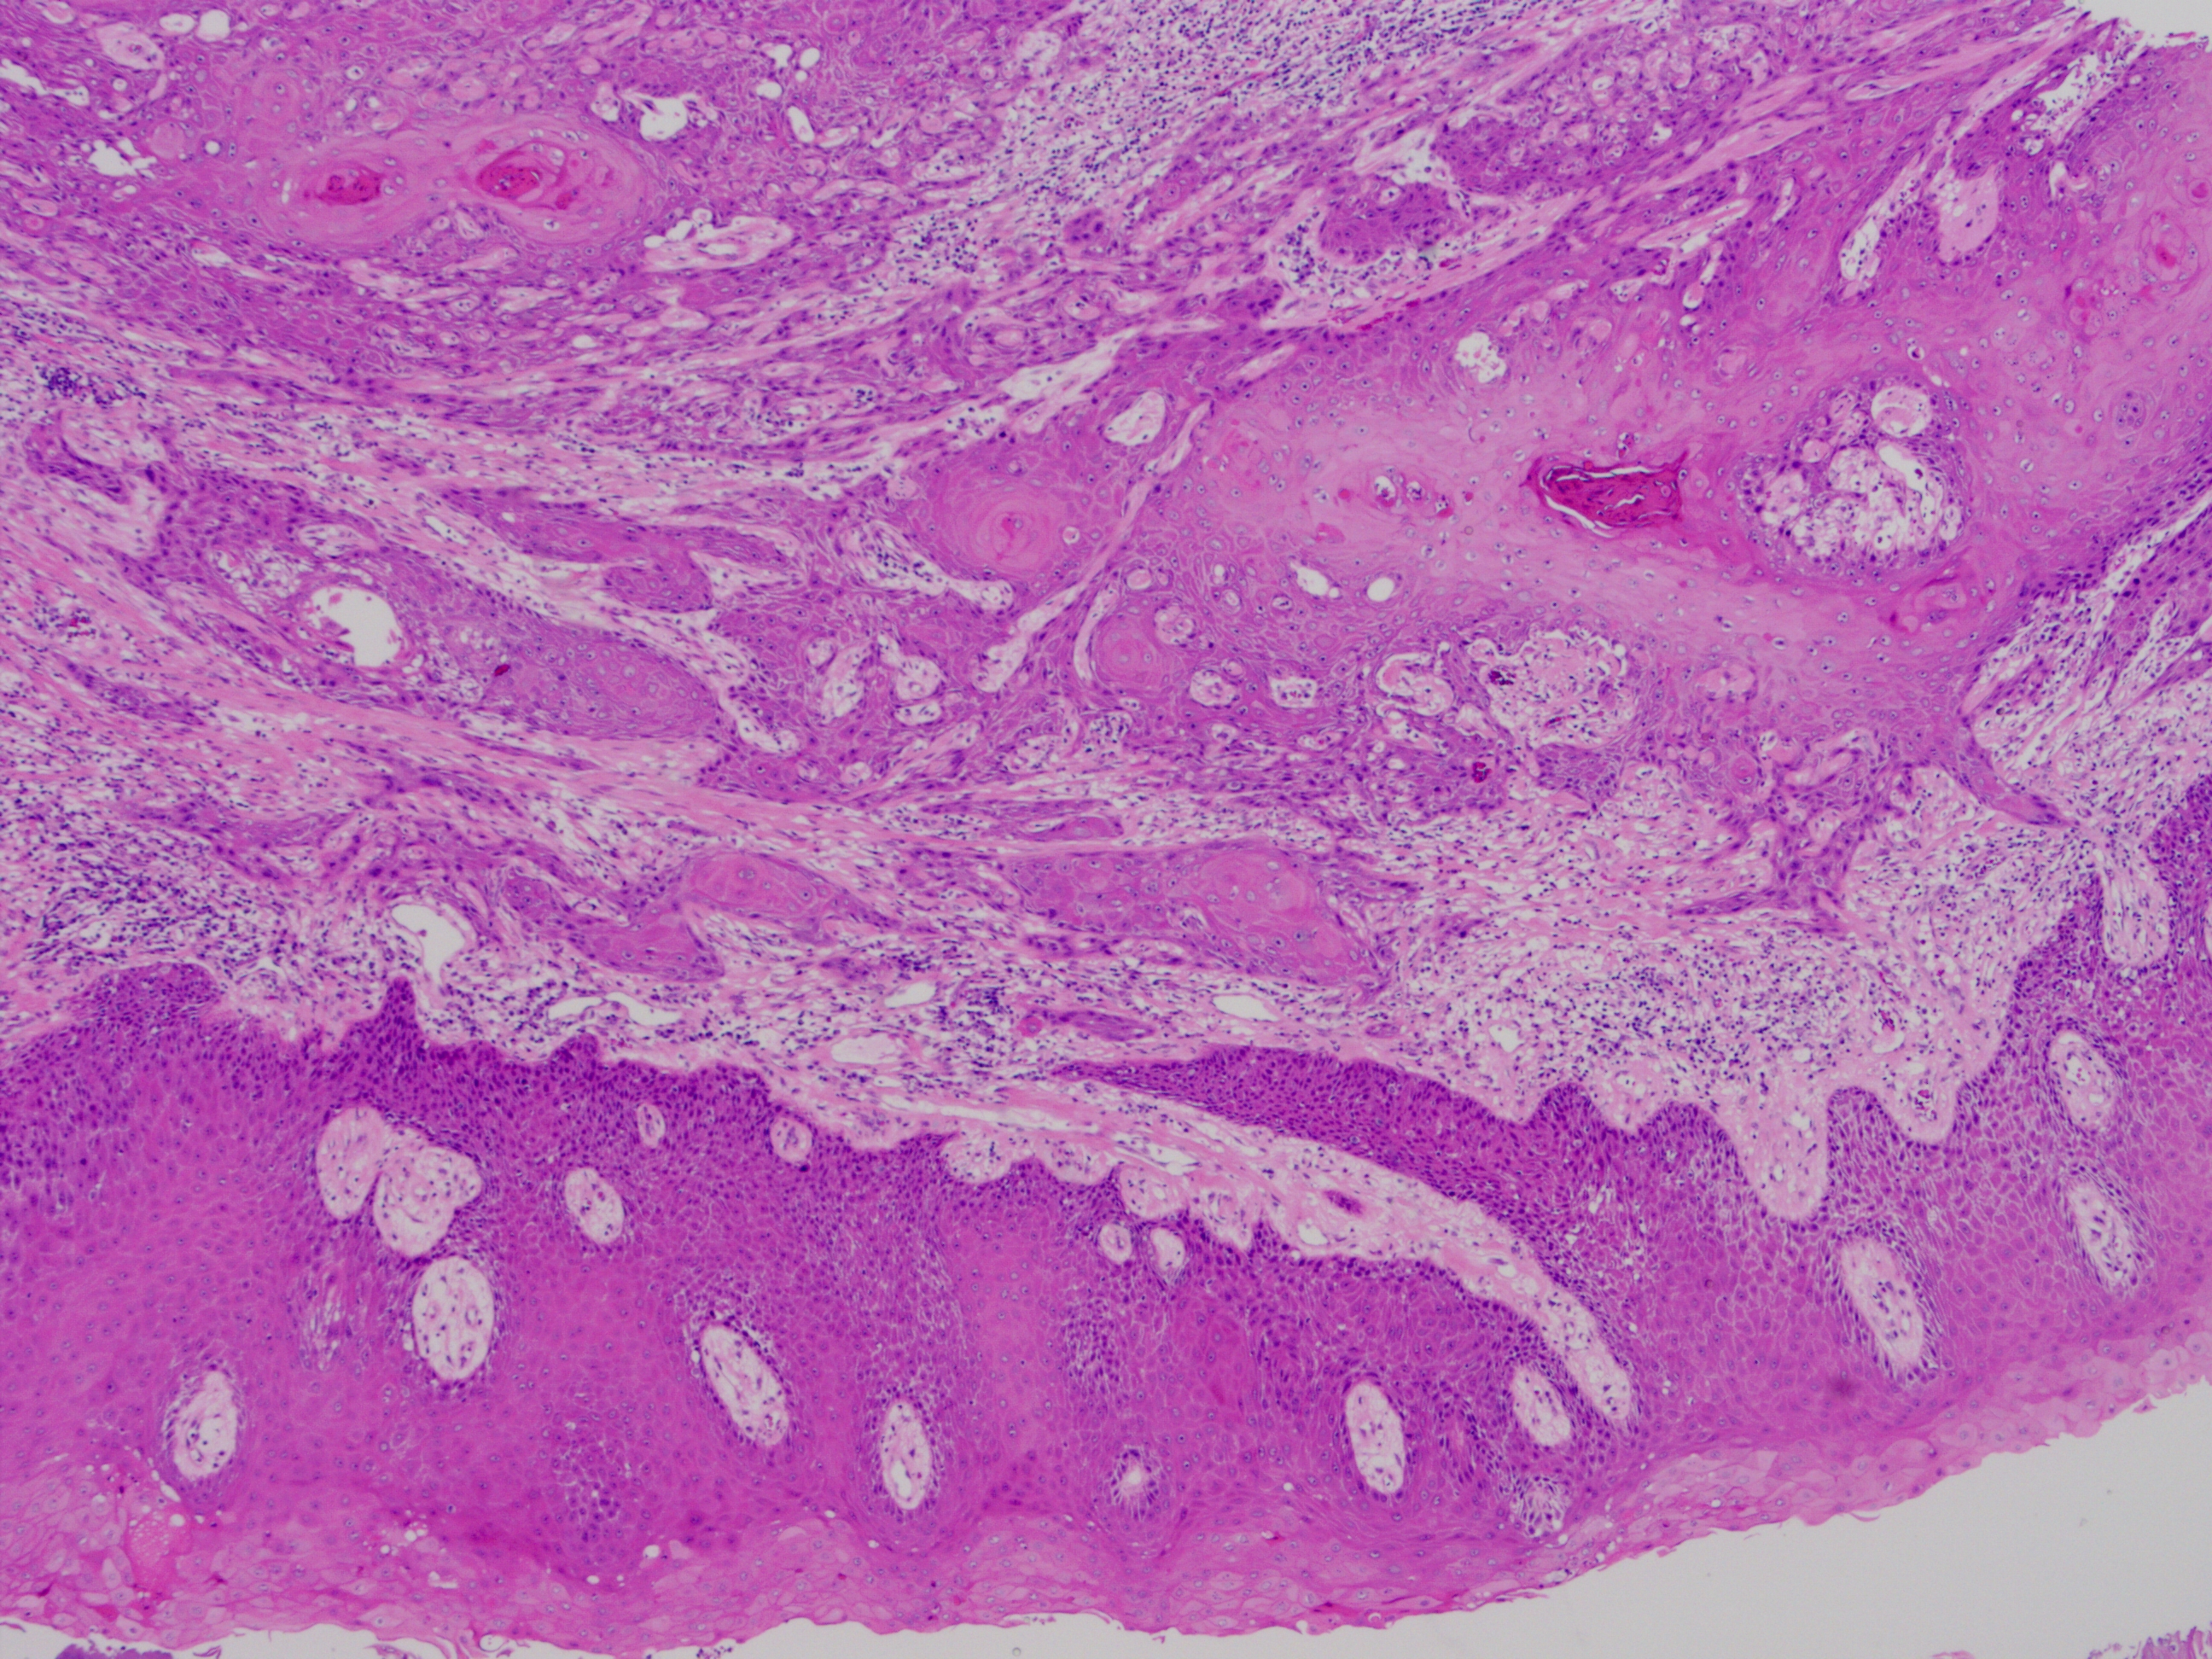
Above: 4× objective.
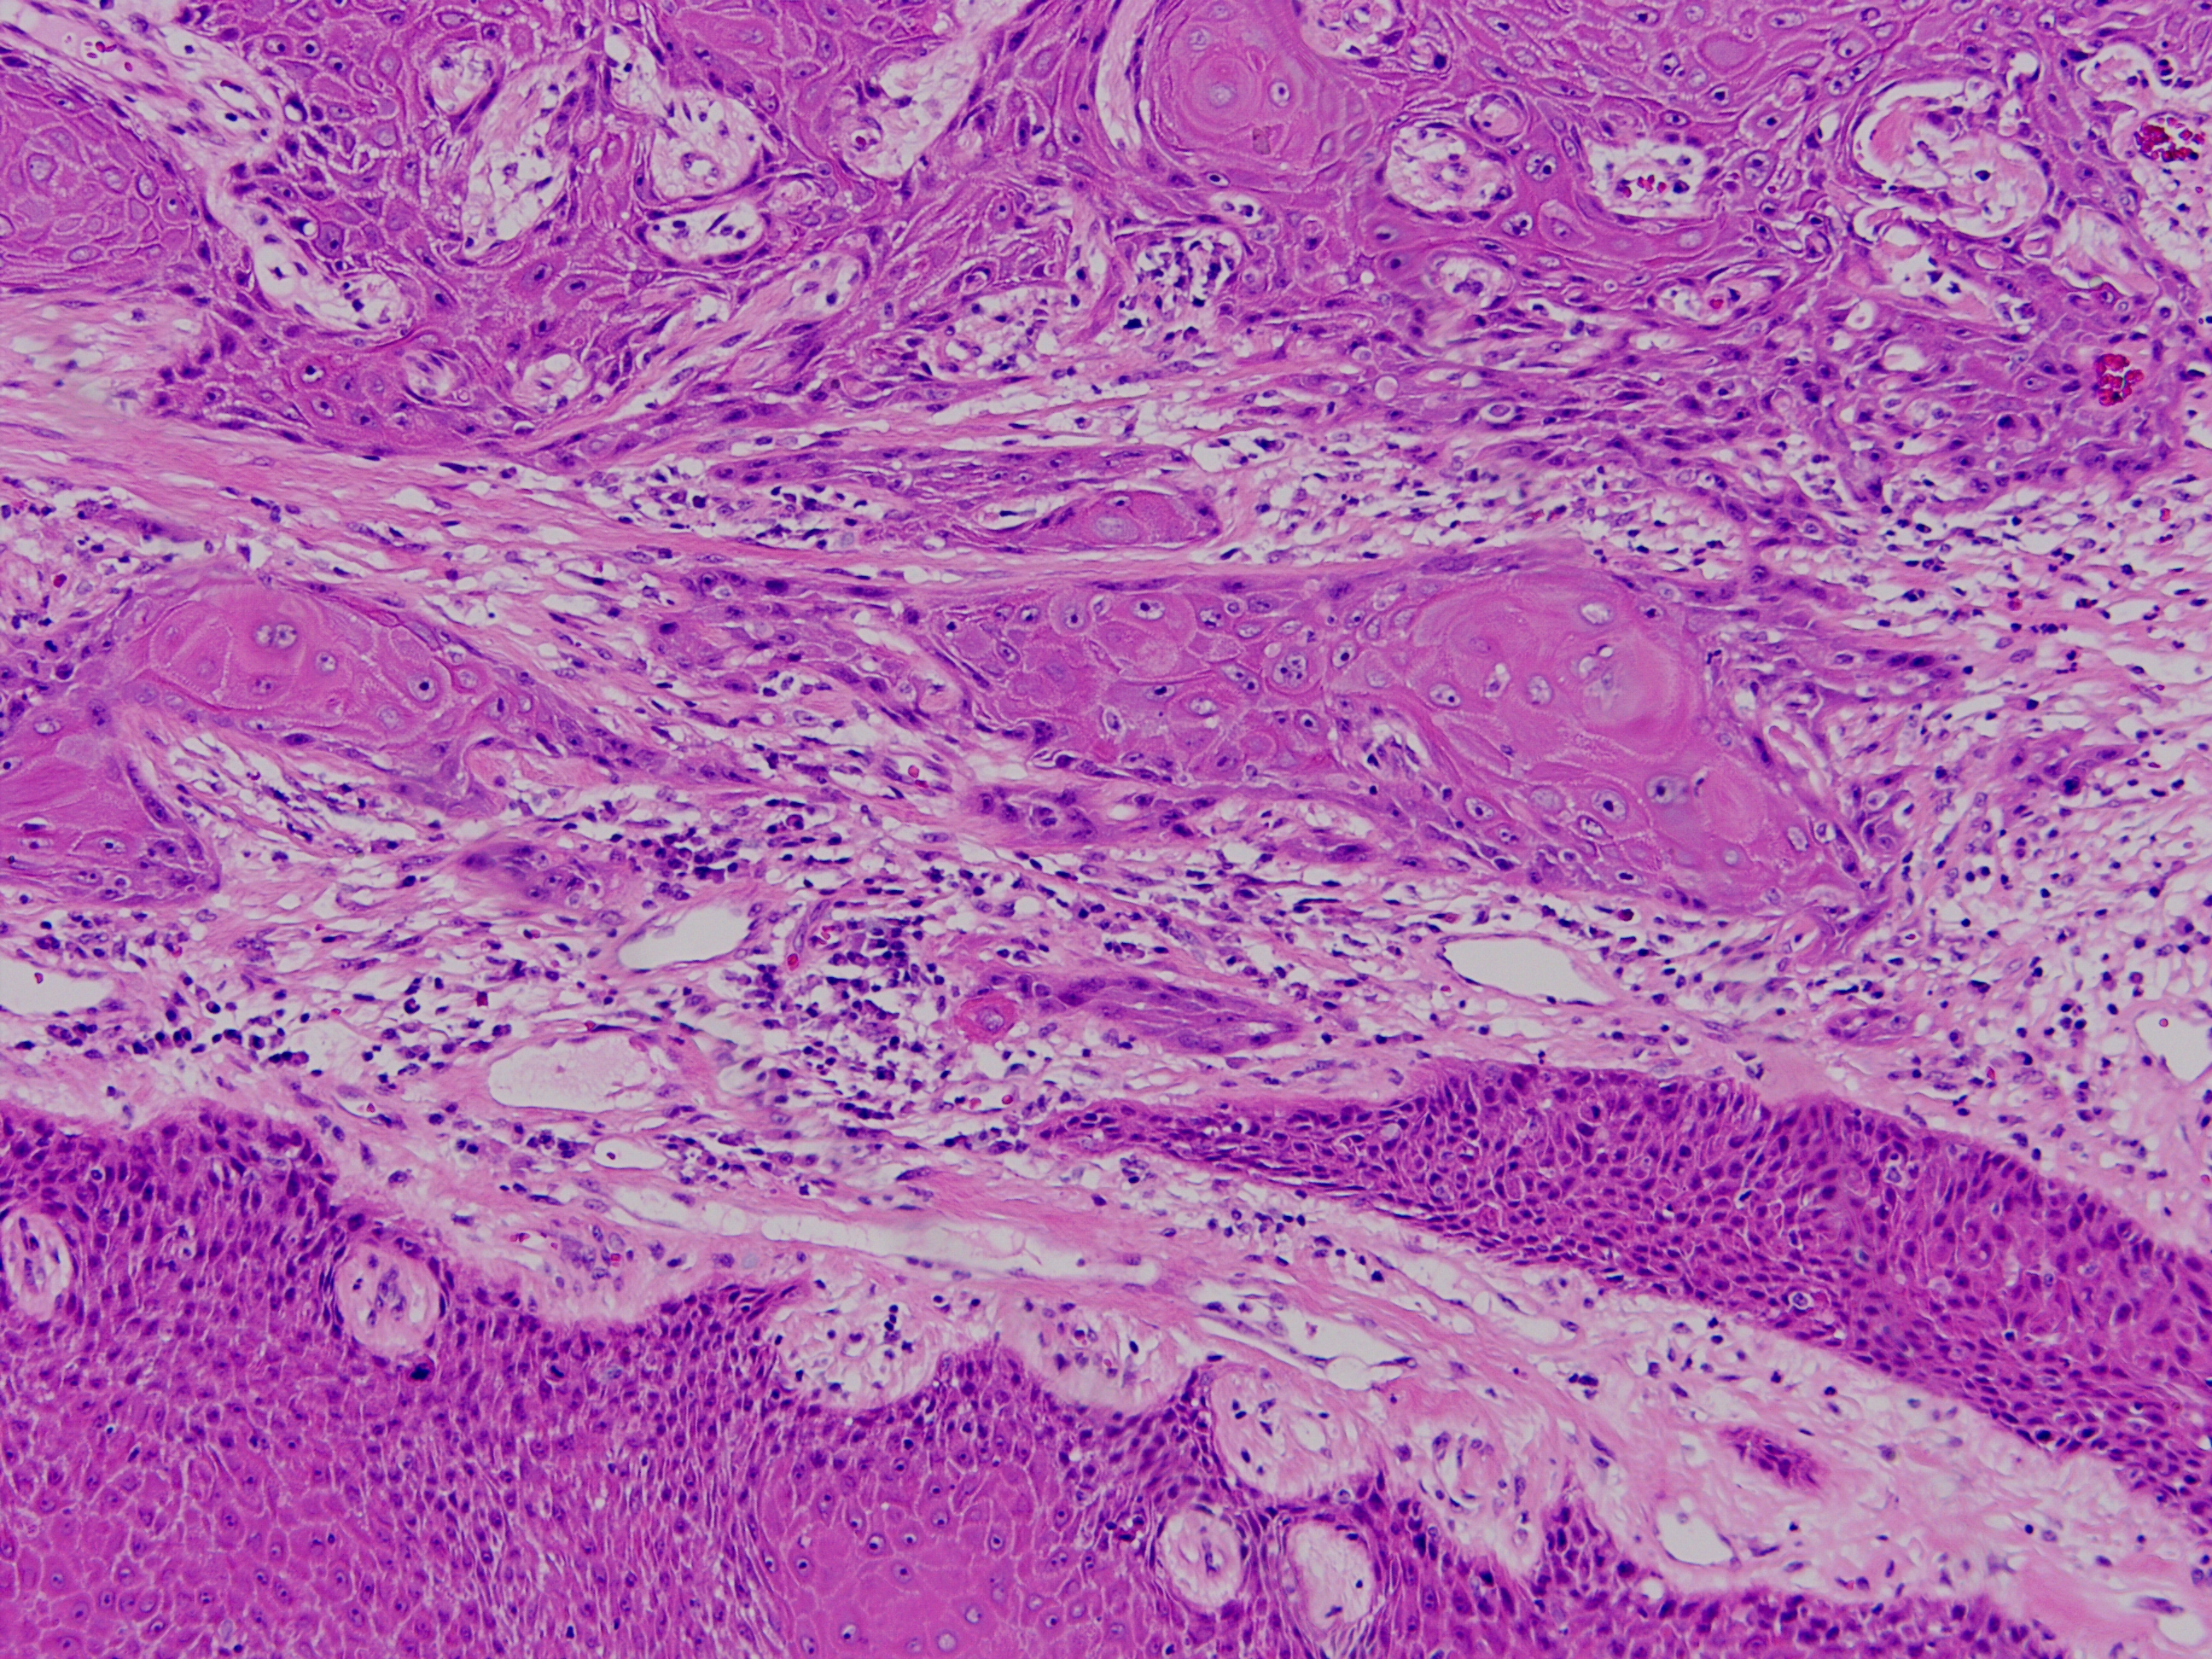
Above: 10× objective.
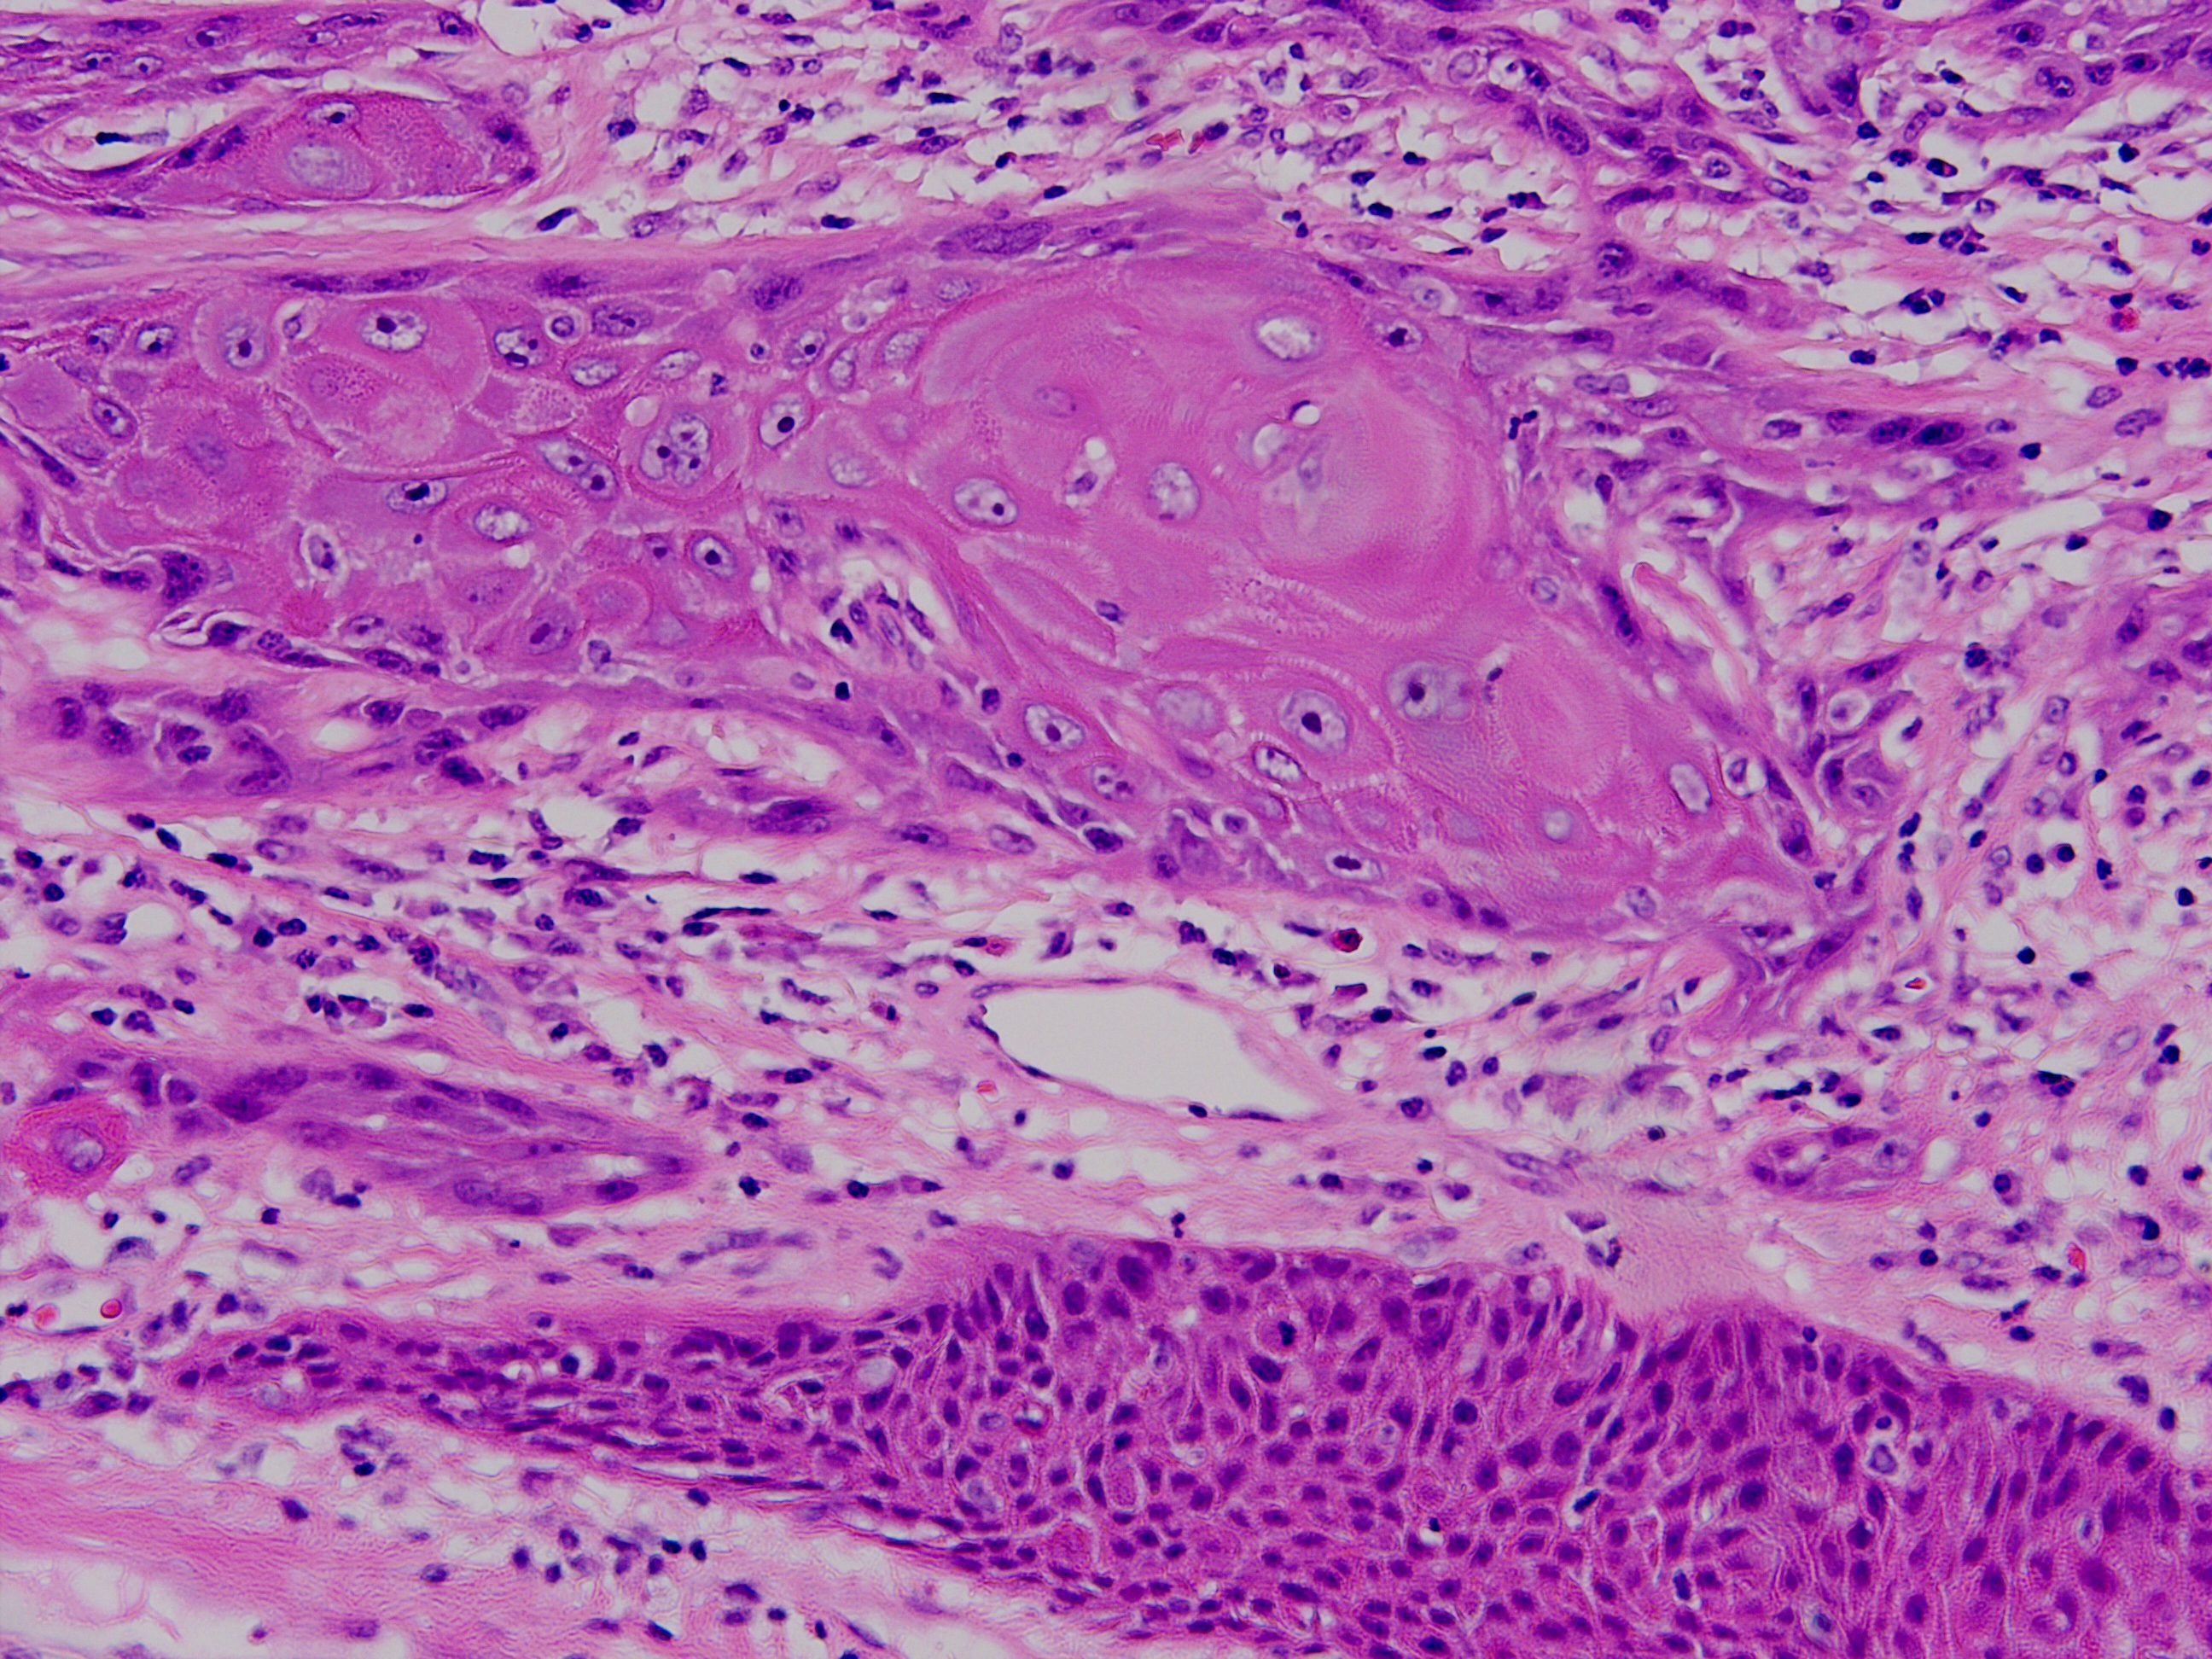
Above: 20× objective.
H&E section from the gingiva or jaw showing the lesion.
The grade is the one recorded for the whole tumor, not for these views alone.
The patient's tumor was reported as oral squamous cell carcinoma, moderately differentiated.